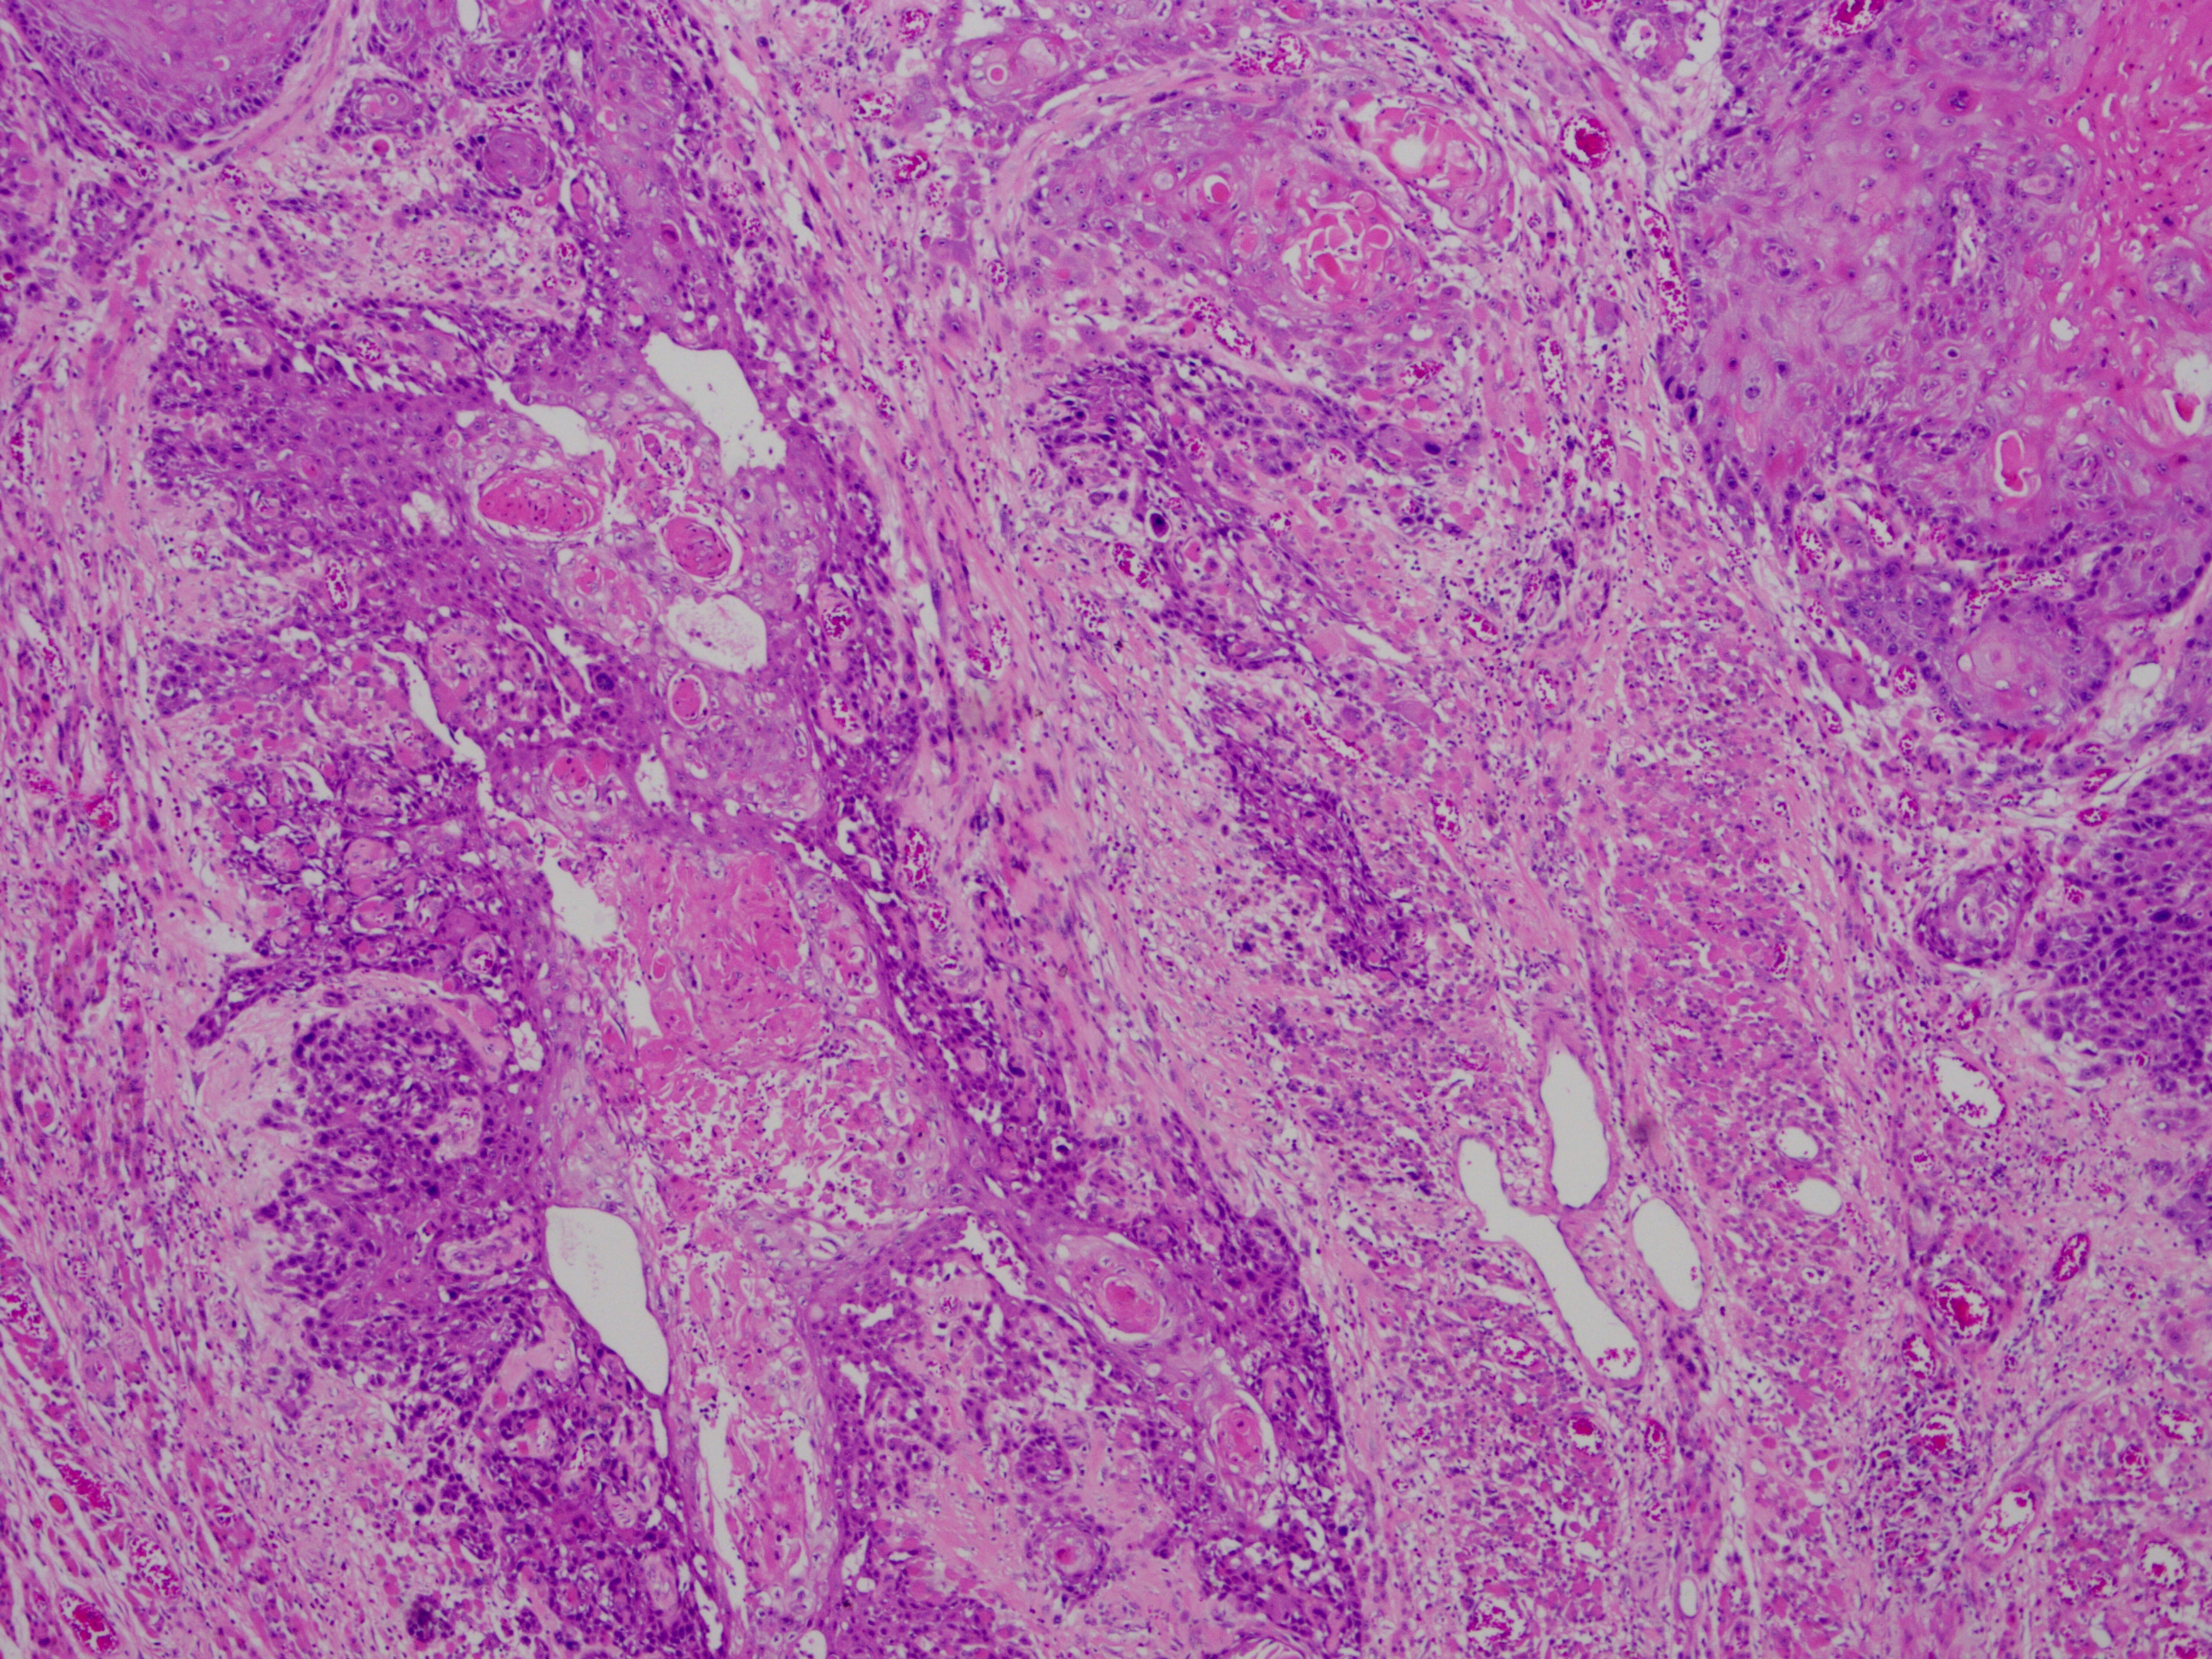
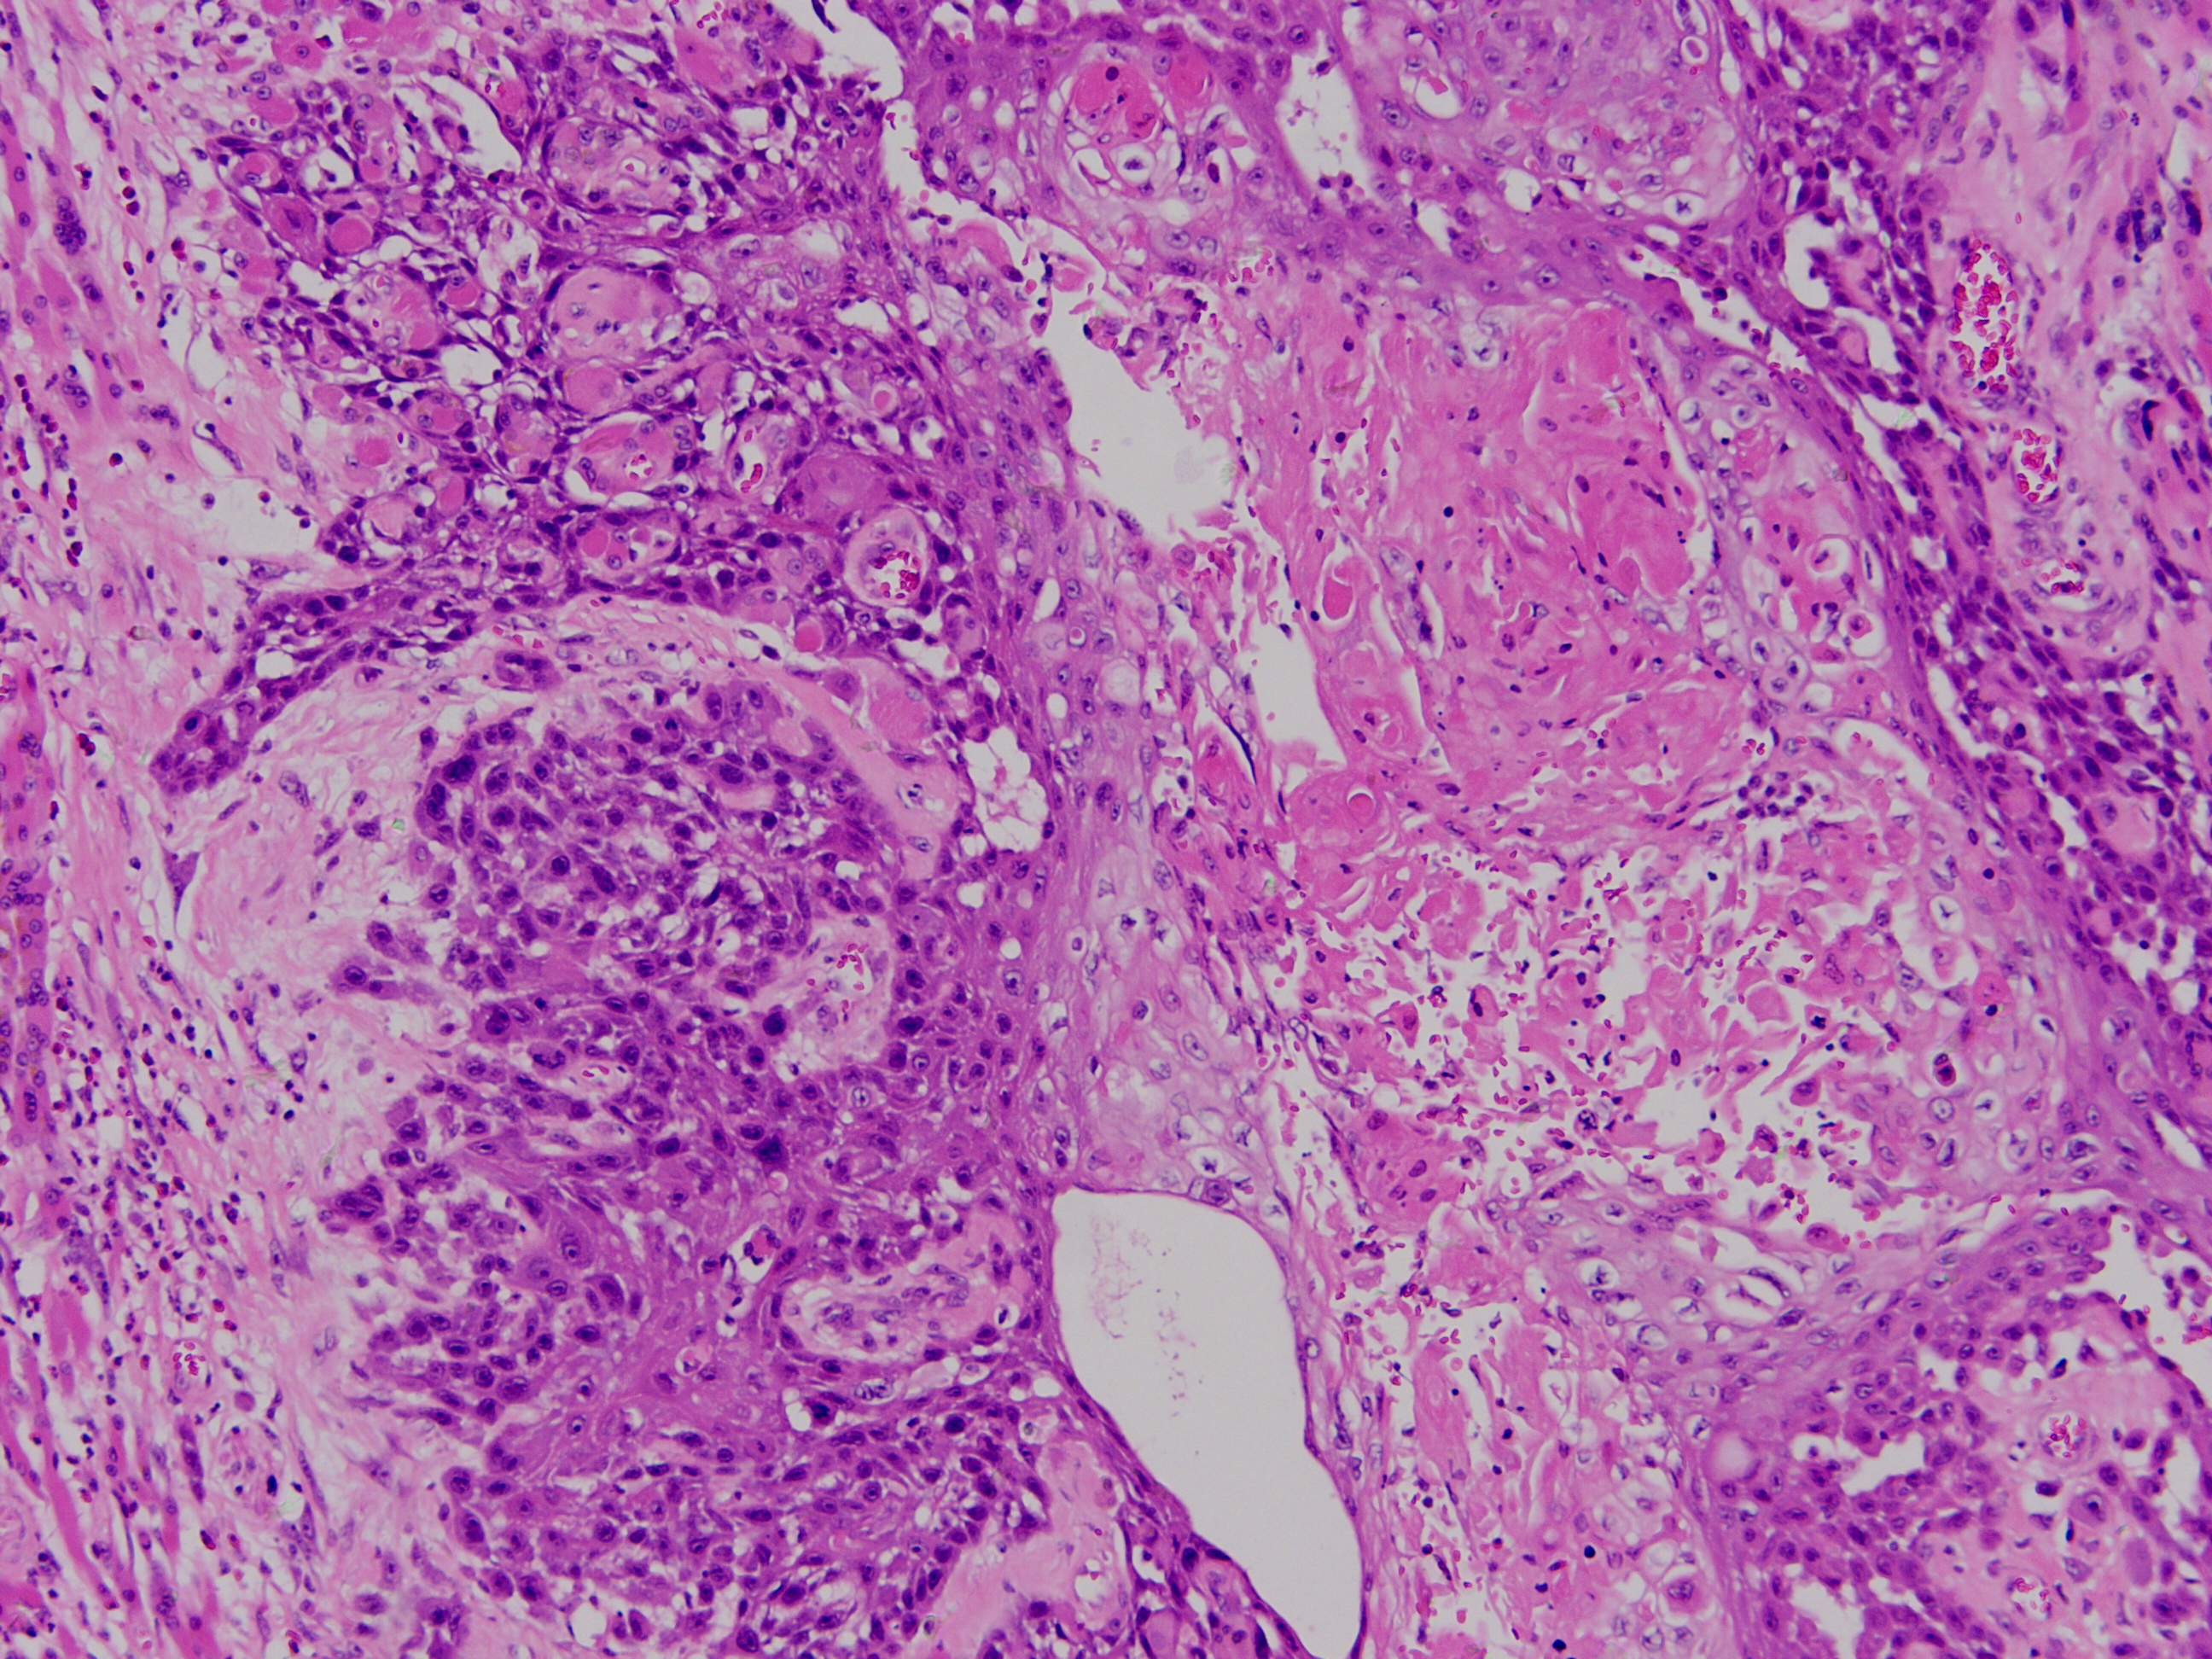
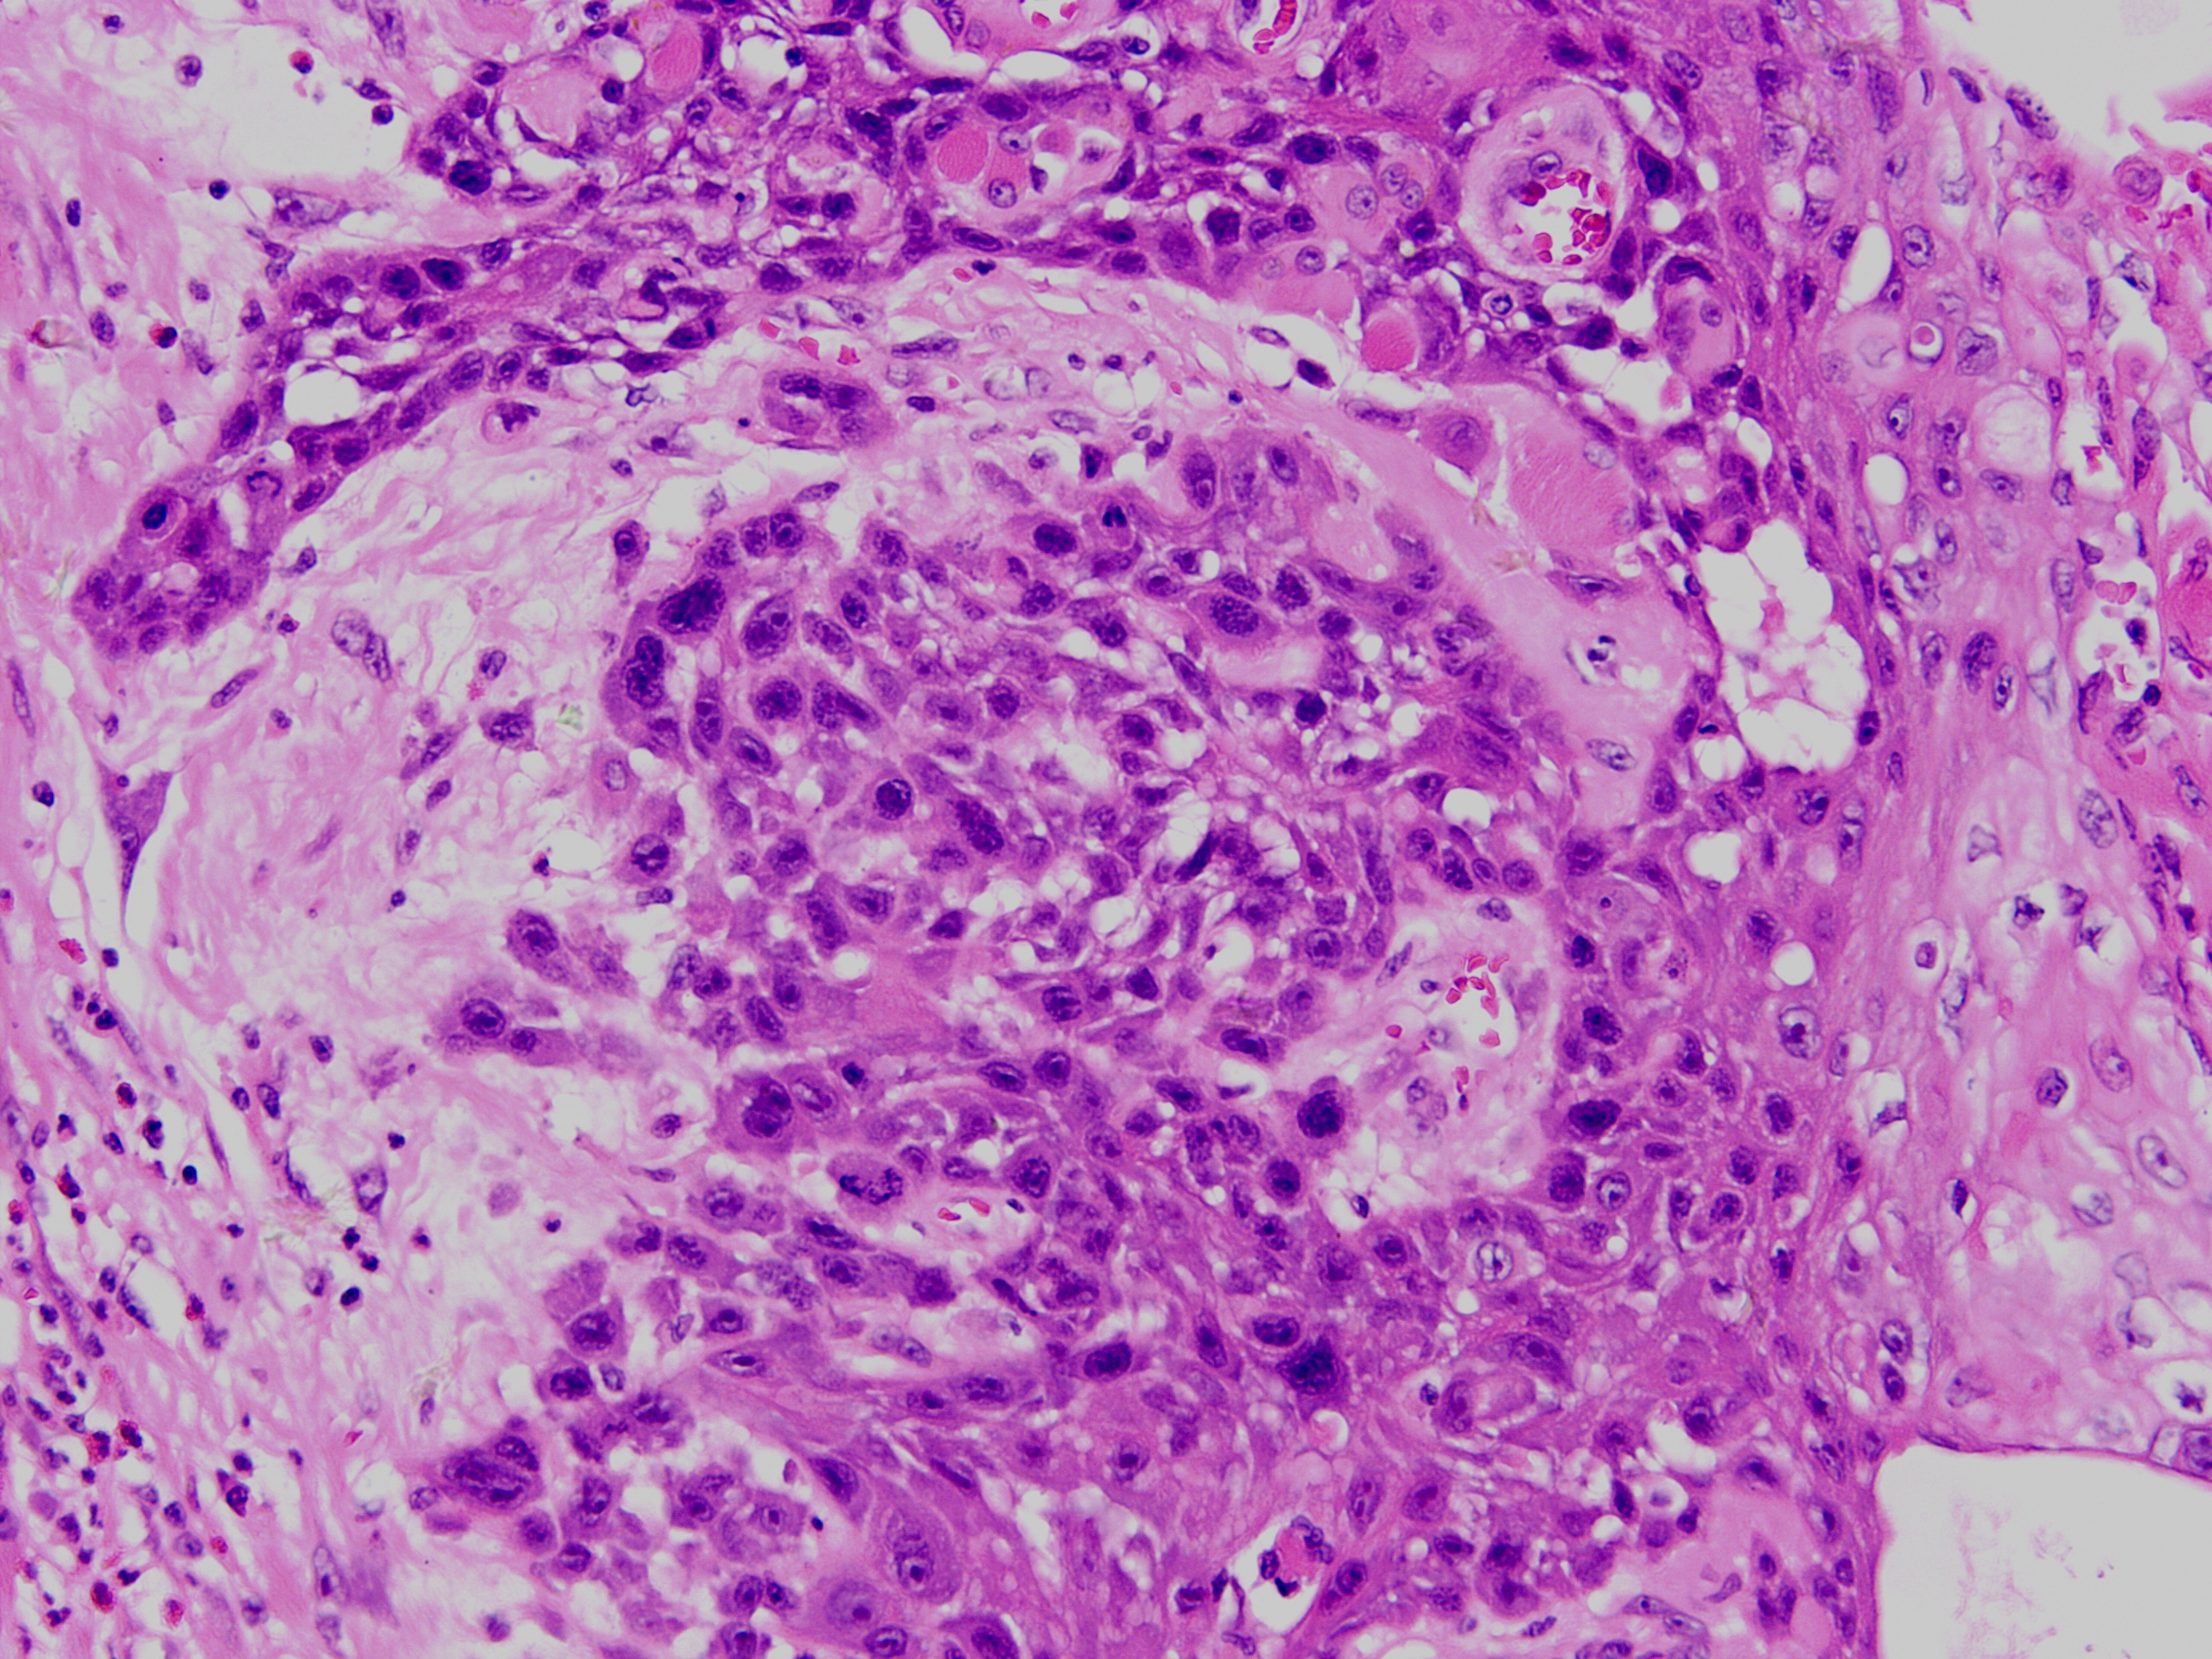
Histology of a lesion of the tongue (H&E). The pathologist photographed the tumor core at total magnifications of 40×, 100× and 200×, in that order.
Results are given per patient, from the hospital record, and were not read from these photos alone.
The patient's tumor was reported as moderately differentiated squamous cell carcinoma (G2). There is no record of vascular invasion, perineural invasion (PNI) or lymph node metastasis. The surgical margin was recorded as negative.